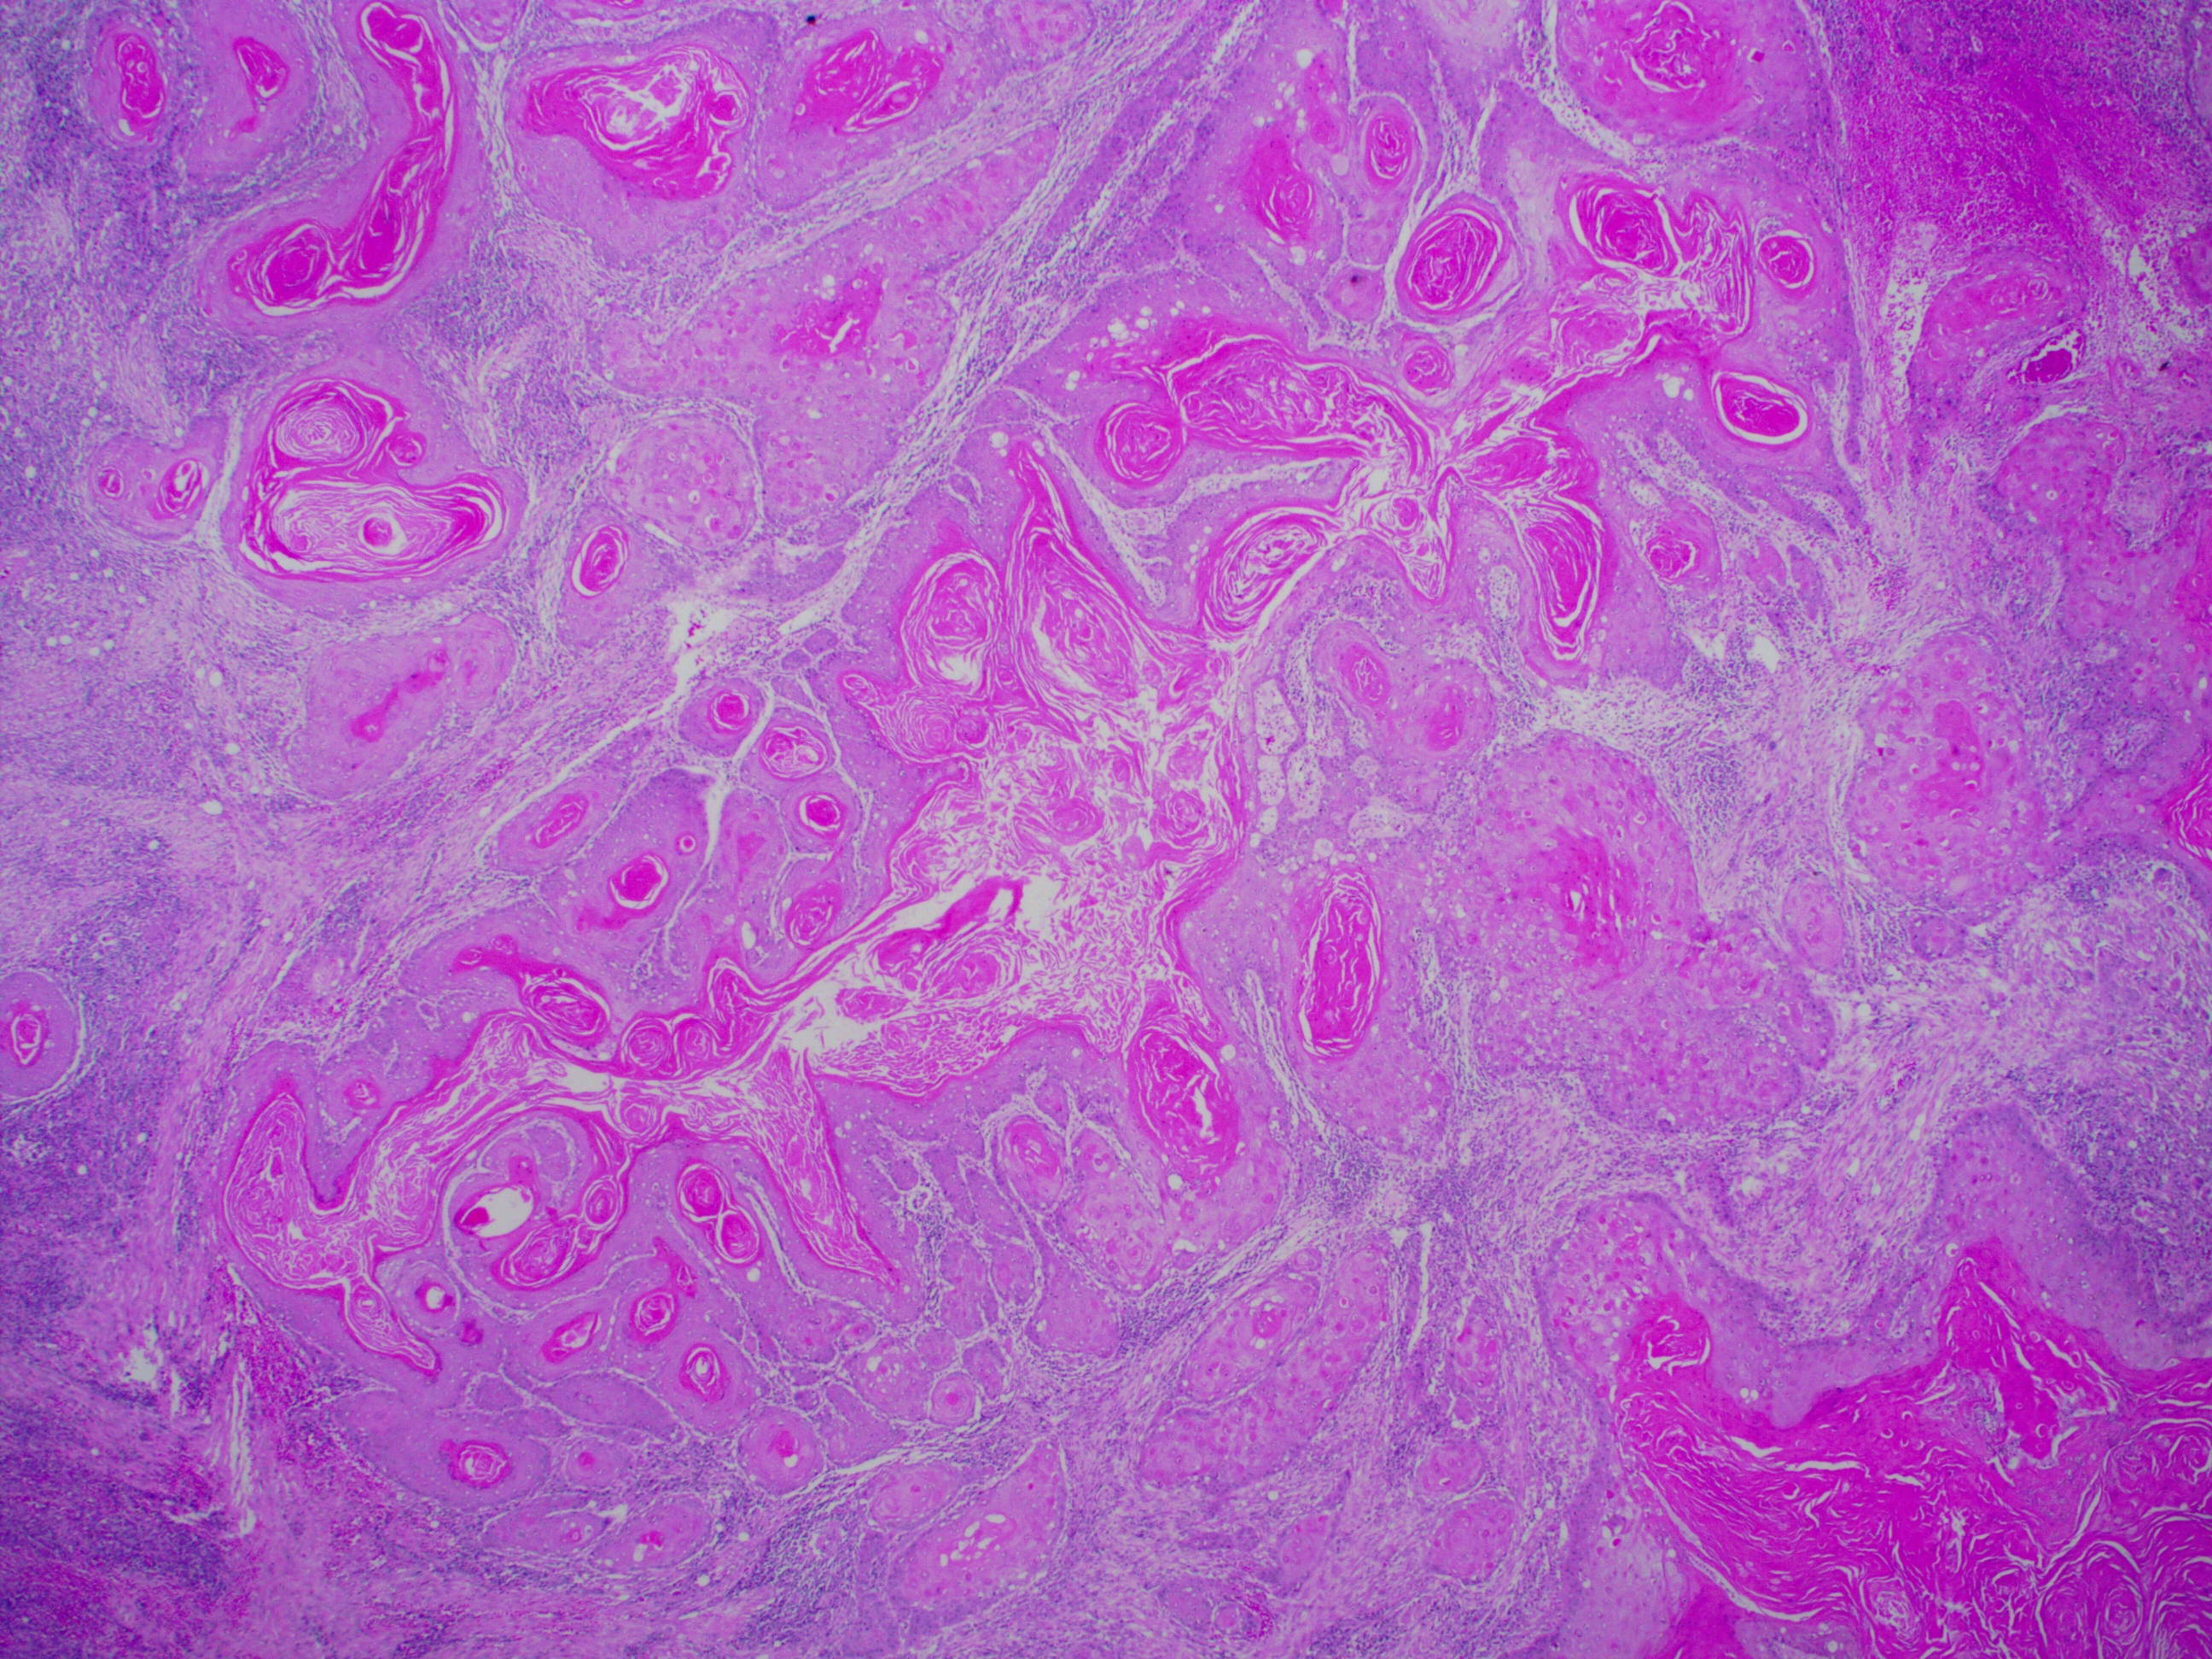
View 1: 2× objective.
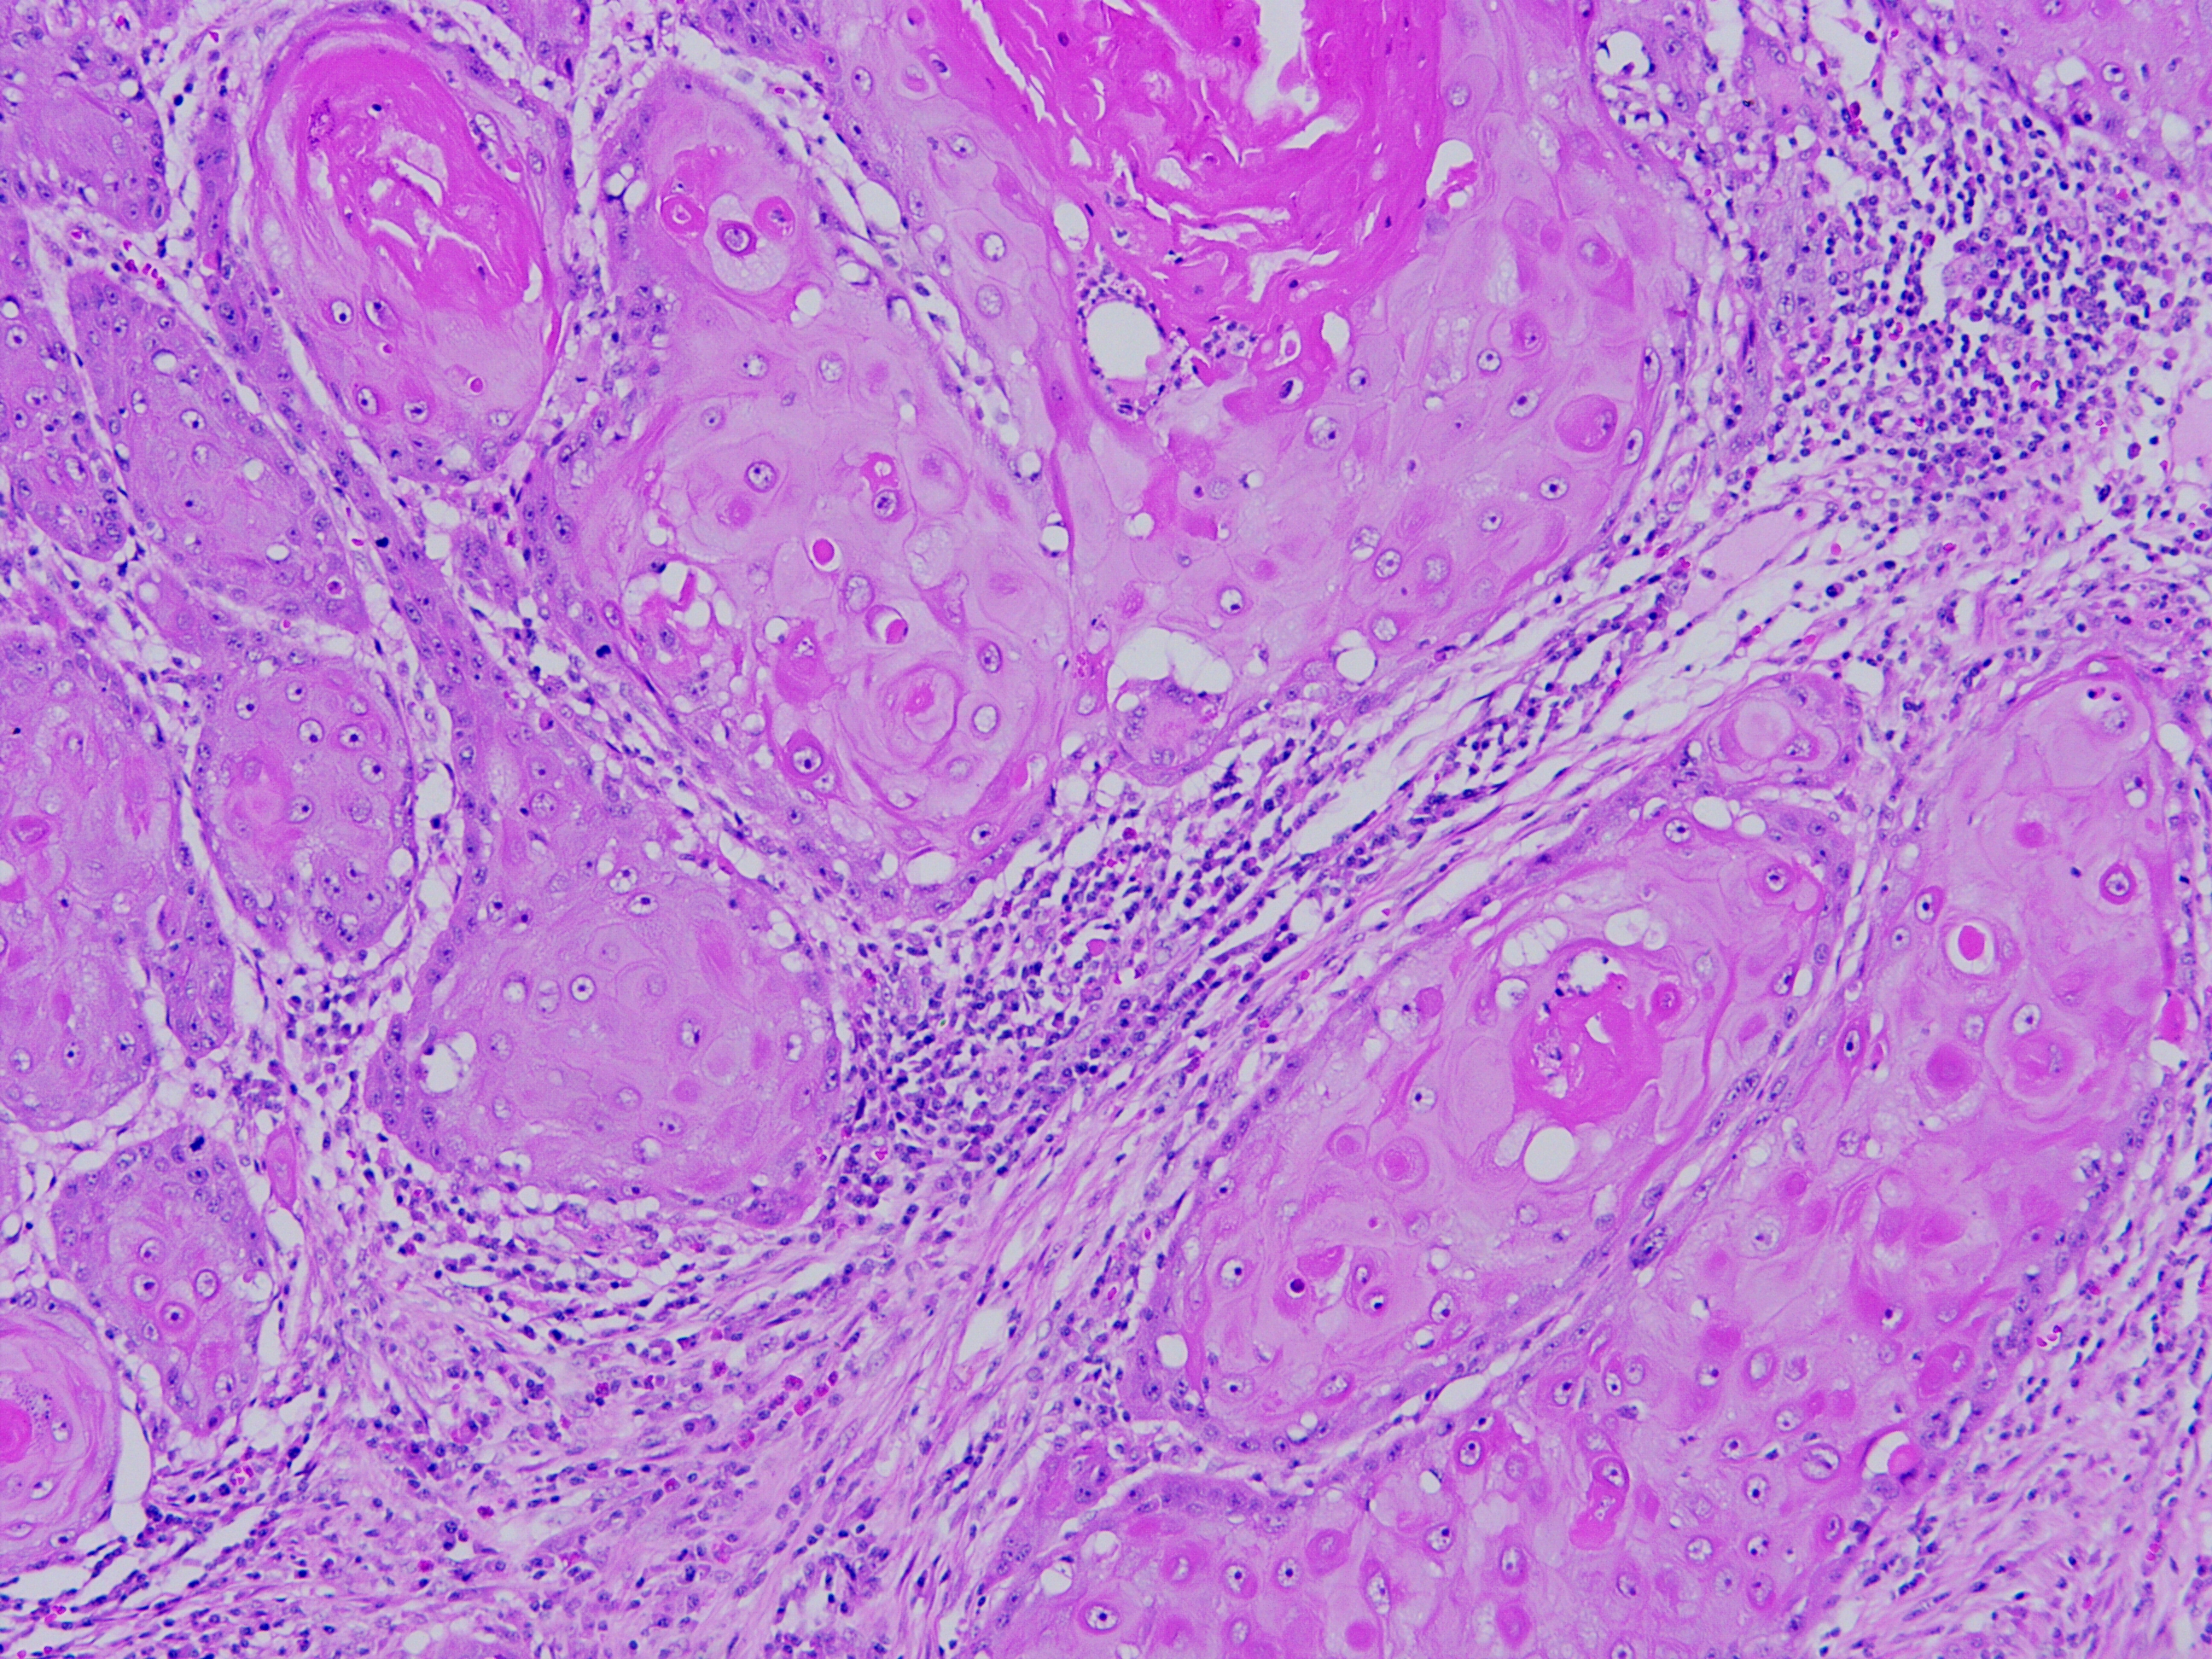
View 2: 10× objective.
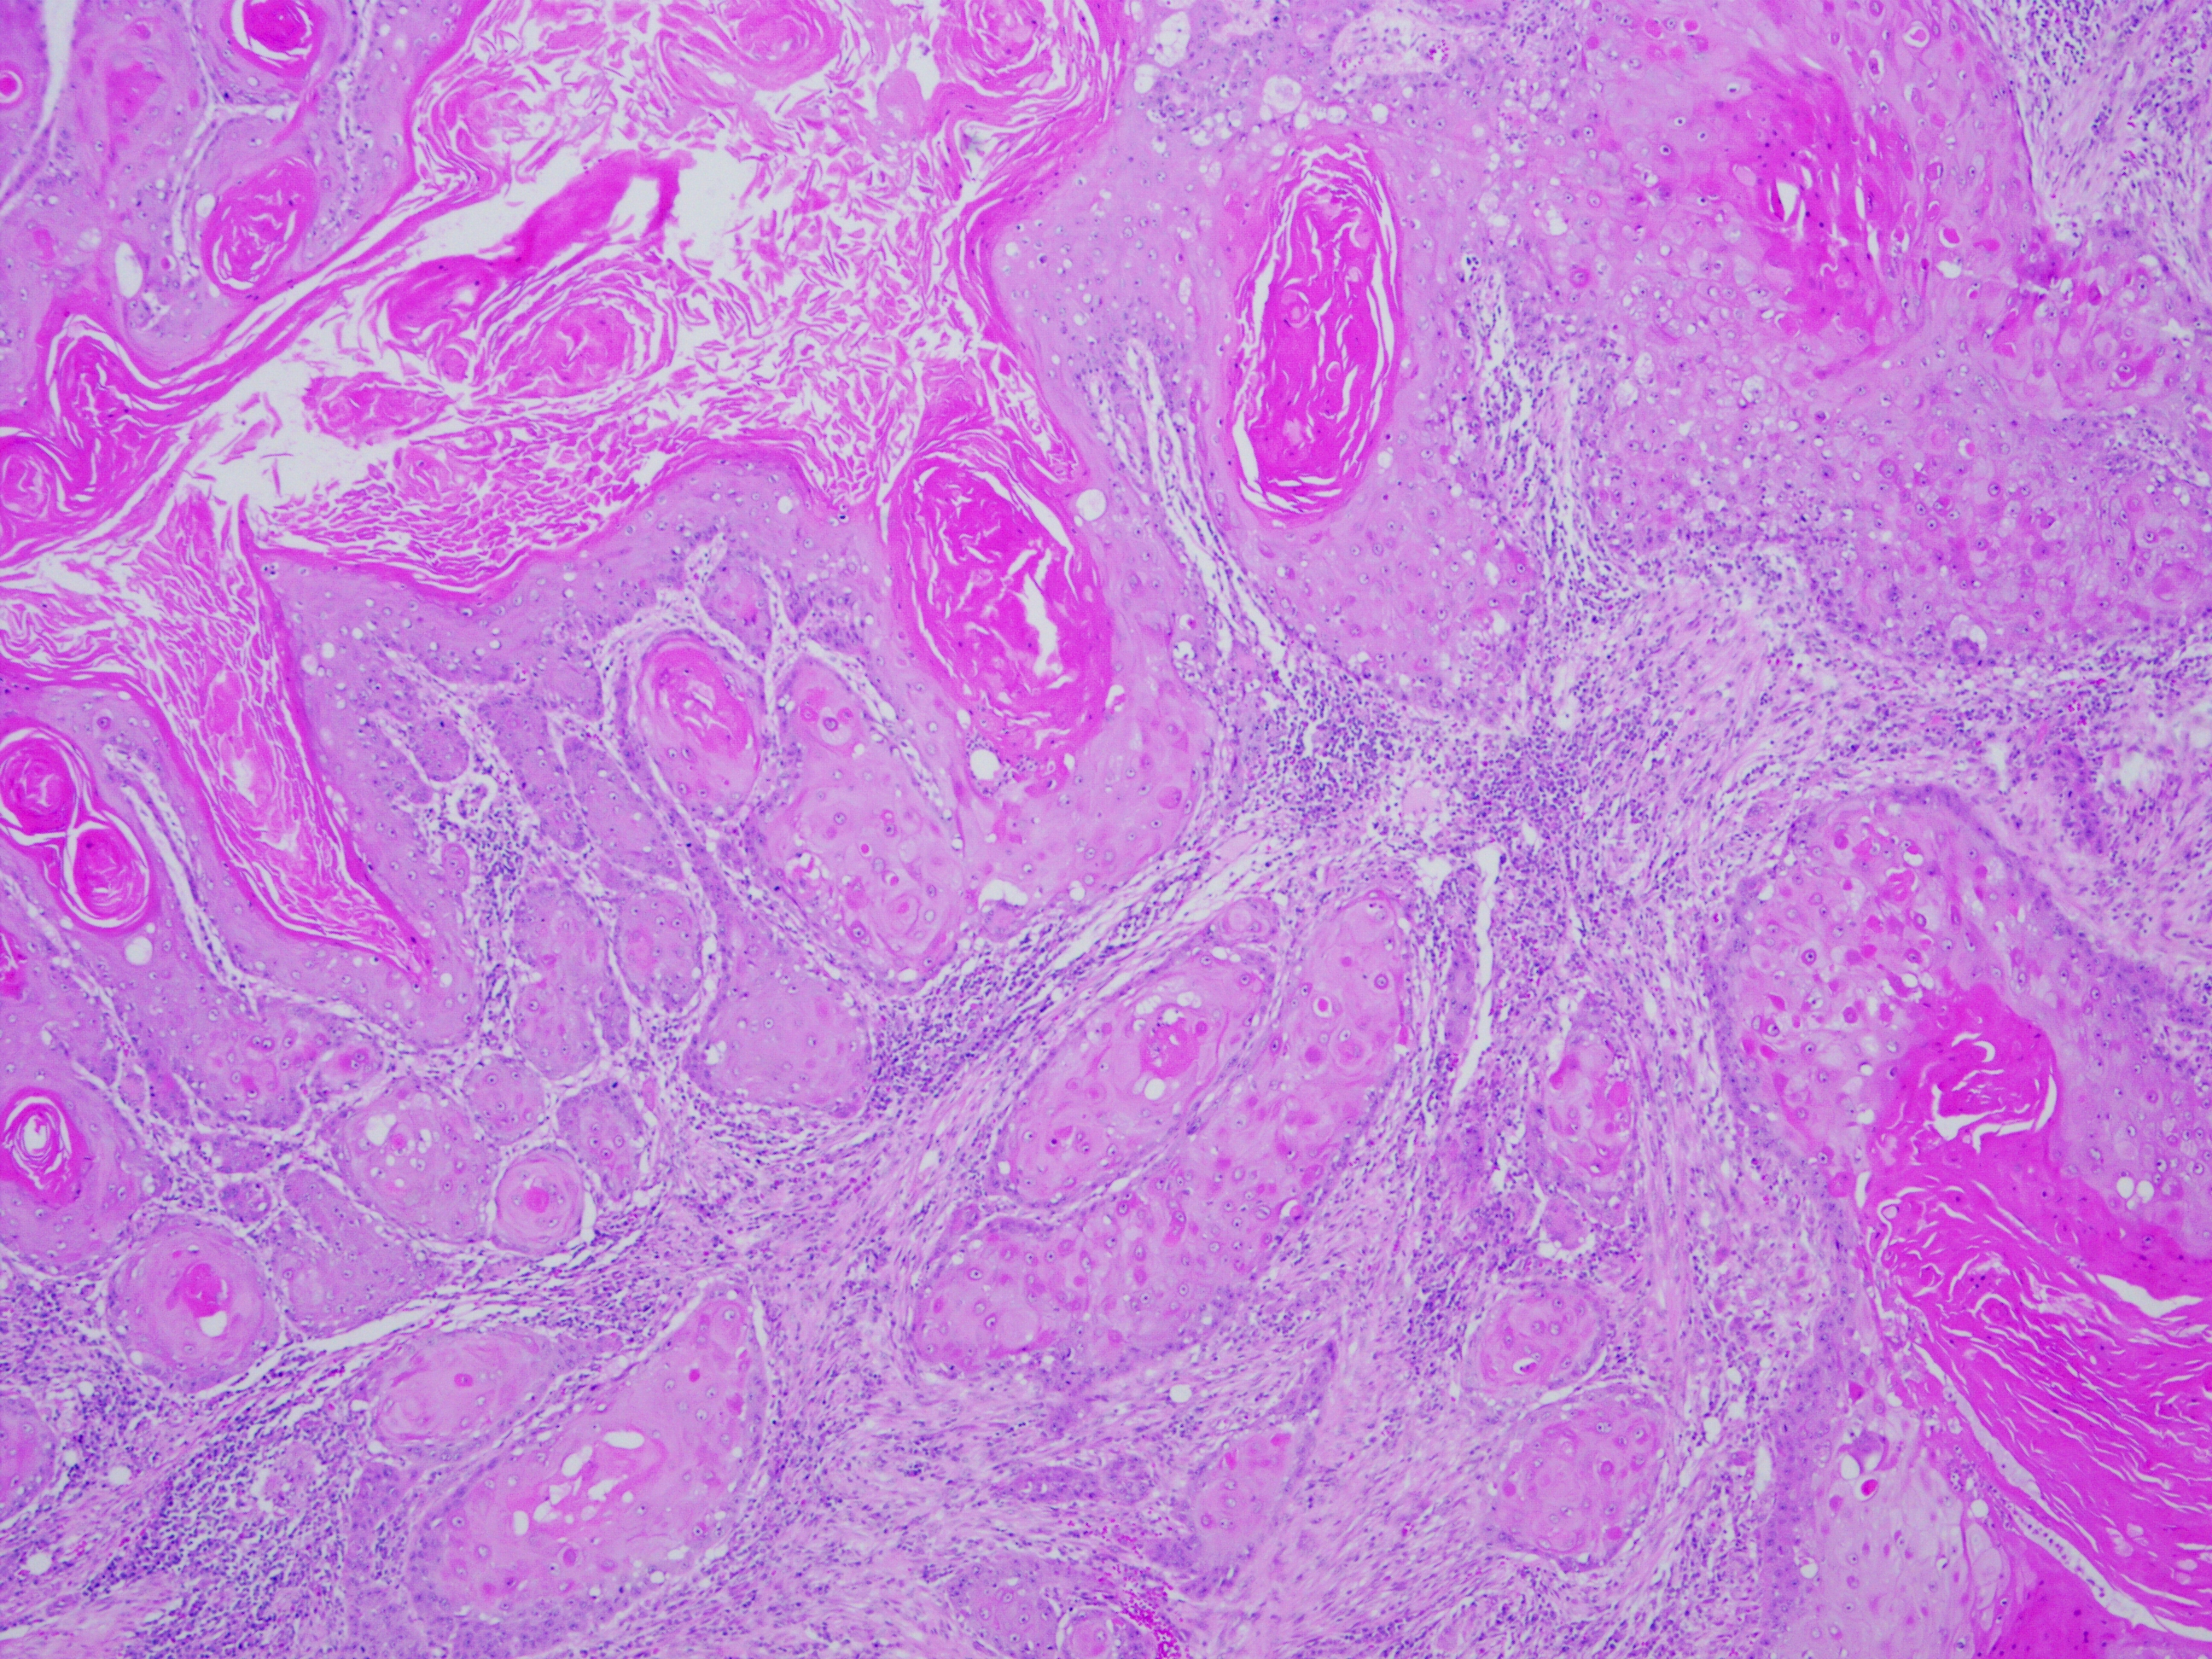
View 3: 4× objective.
H&E-stained tissue from a patient who had surgery for a lesion of the tongue. The photos show the center of the lesion.
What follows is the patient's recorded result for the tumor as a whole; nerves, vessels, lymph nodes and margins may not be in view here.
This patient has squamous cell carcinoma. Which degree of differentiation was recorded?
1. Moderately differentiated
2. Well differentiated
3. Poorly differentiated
Answer: 1. Moderately differentiated.
The record also documents perineural invasion (PNI) and metastasis to head and neck lymph nodes. There is no record of vascular invasion. The record gives the surgical margin as clear of tumor.